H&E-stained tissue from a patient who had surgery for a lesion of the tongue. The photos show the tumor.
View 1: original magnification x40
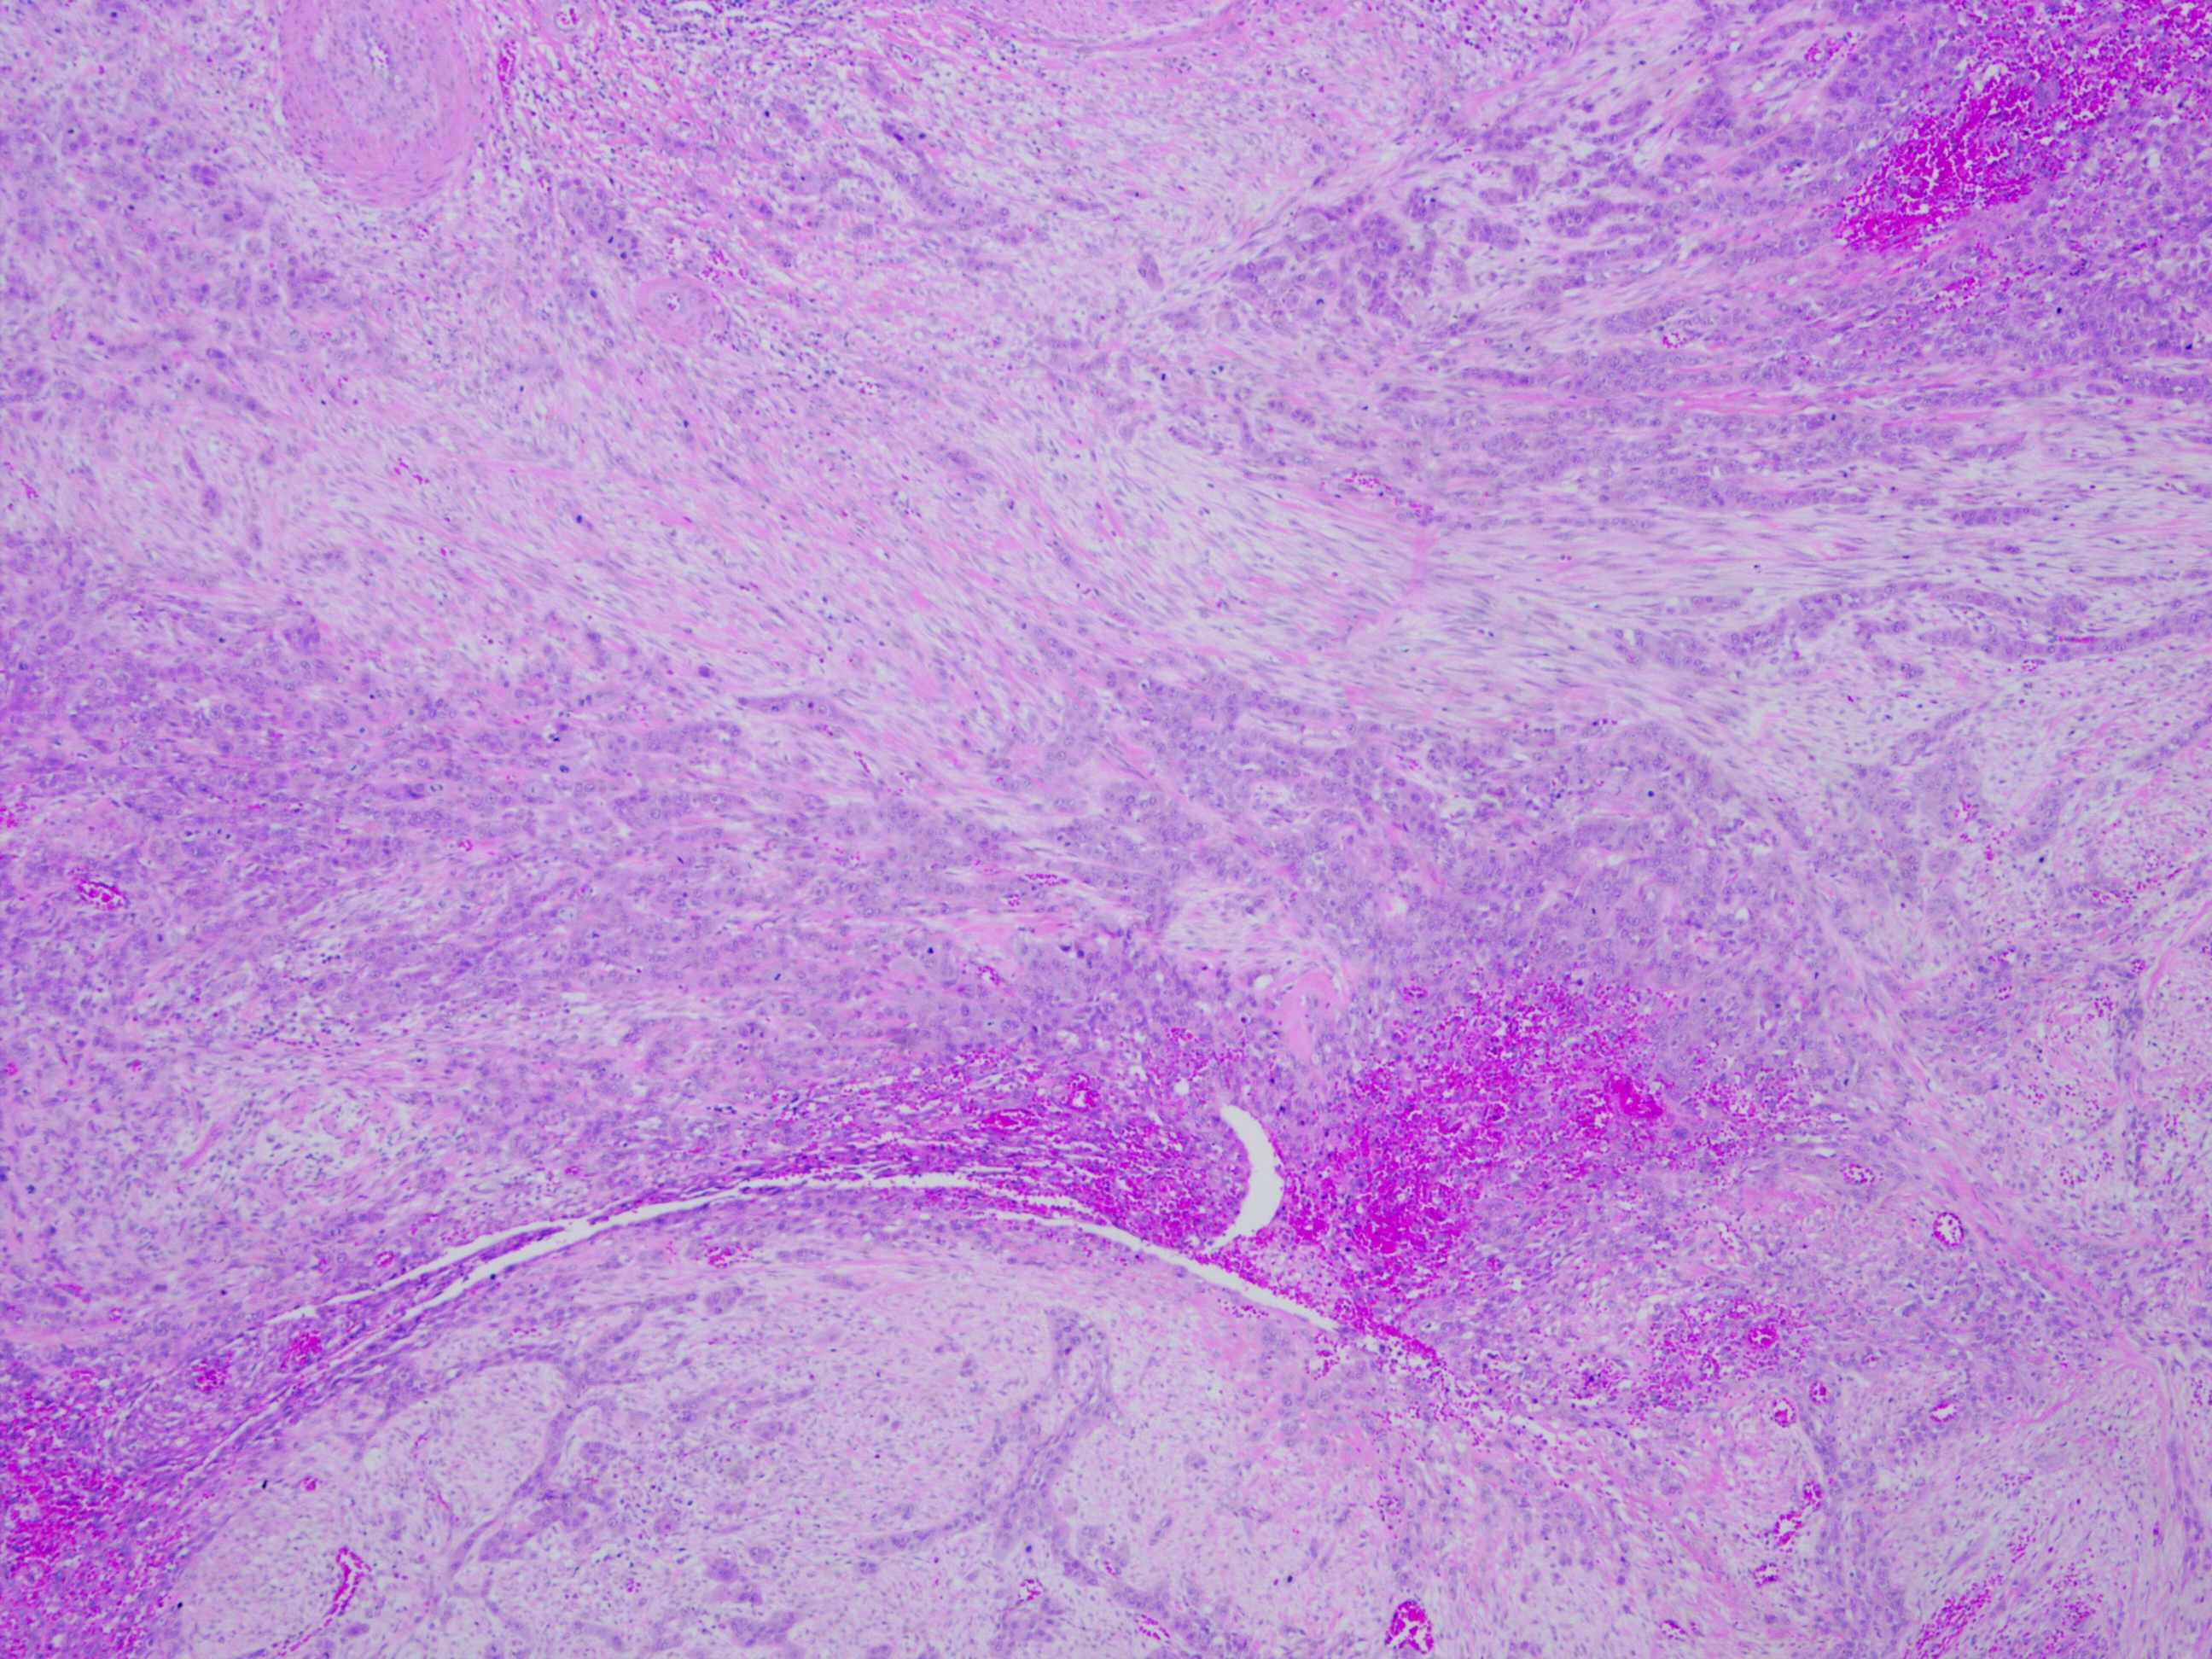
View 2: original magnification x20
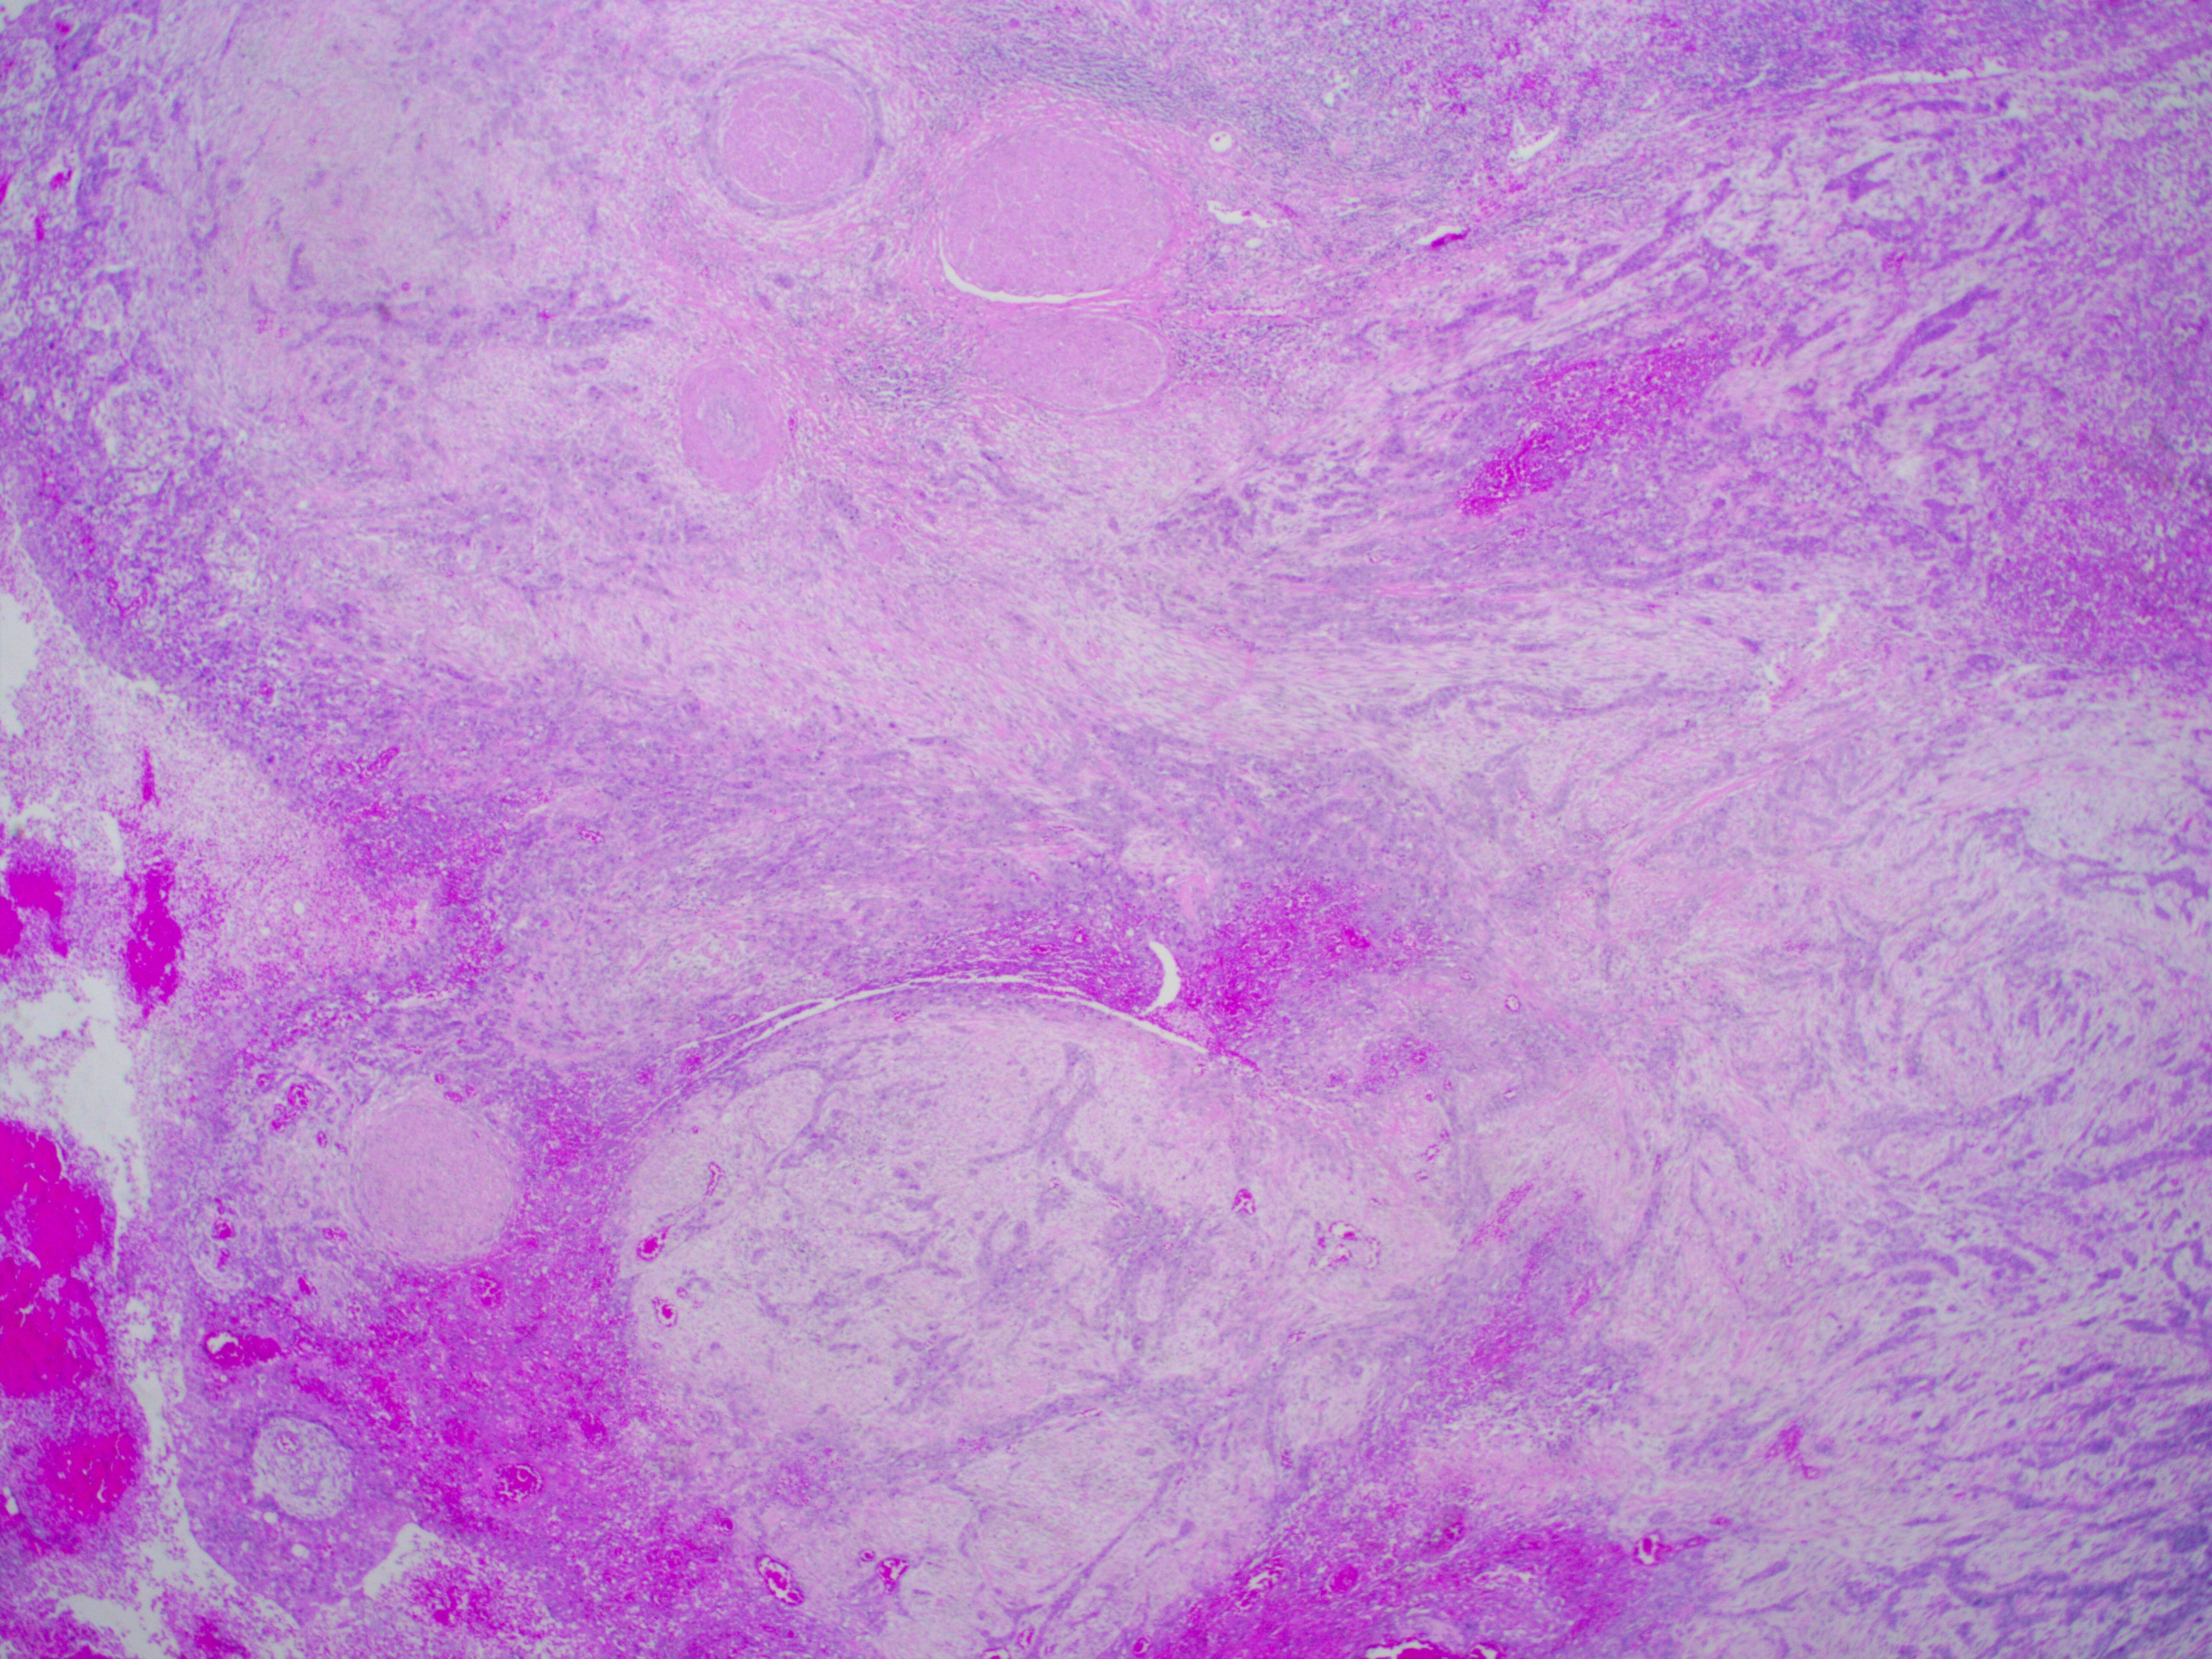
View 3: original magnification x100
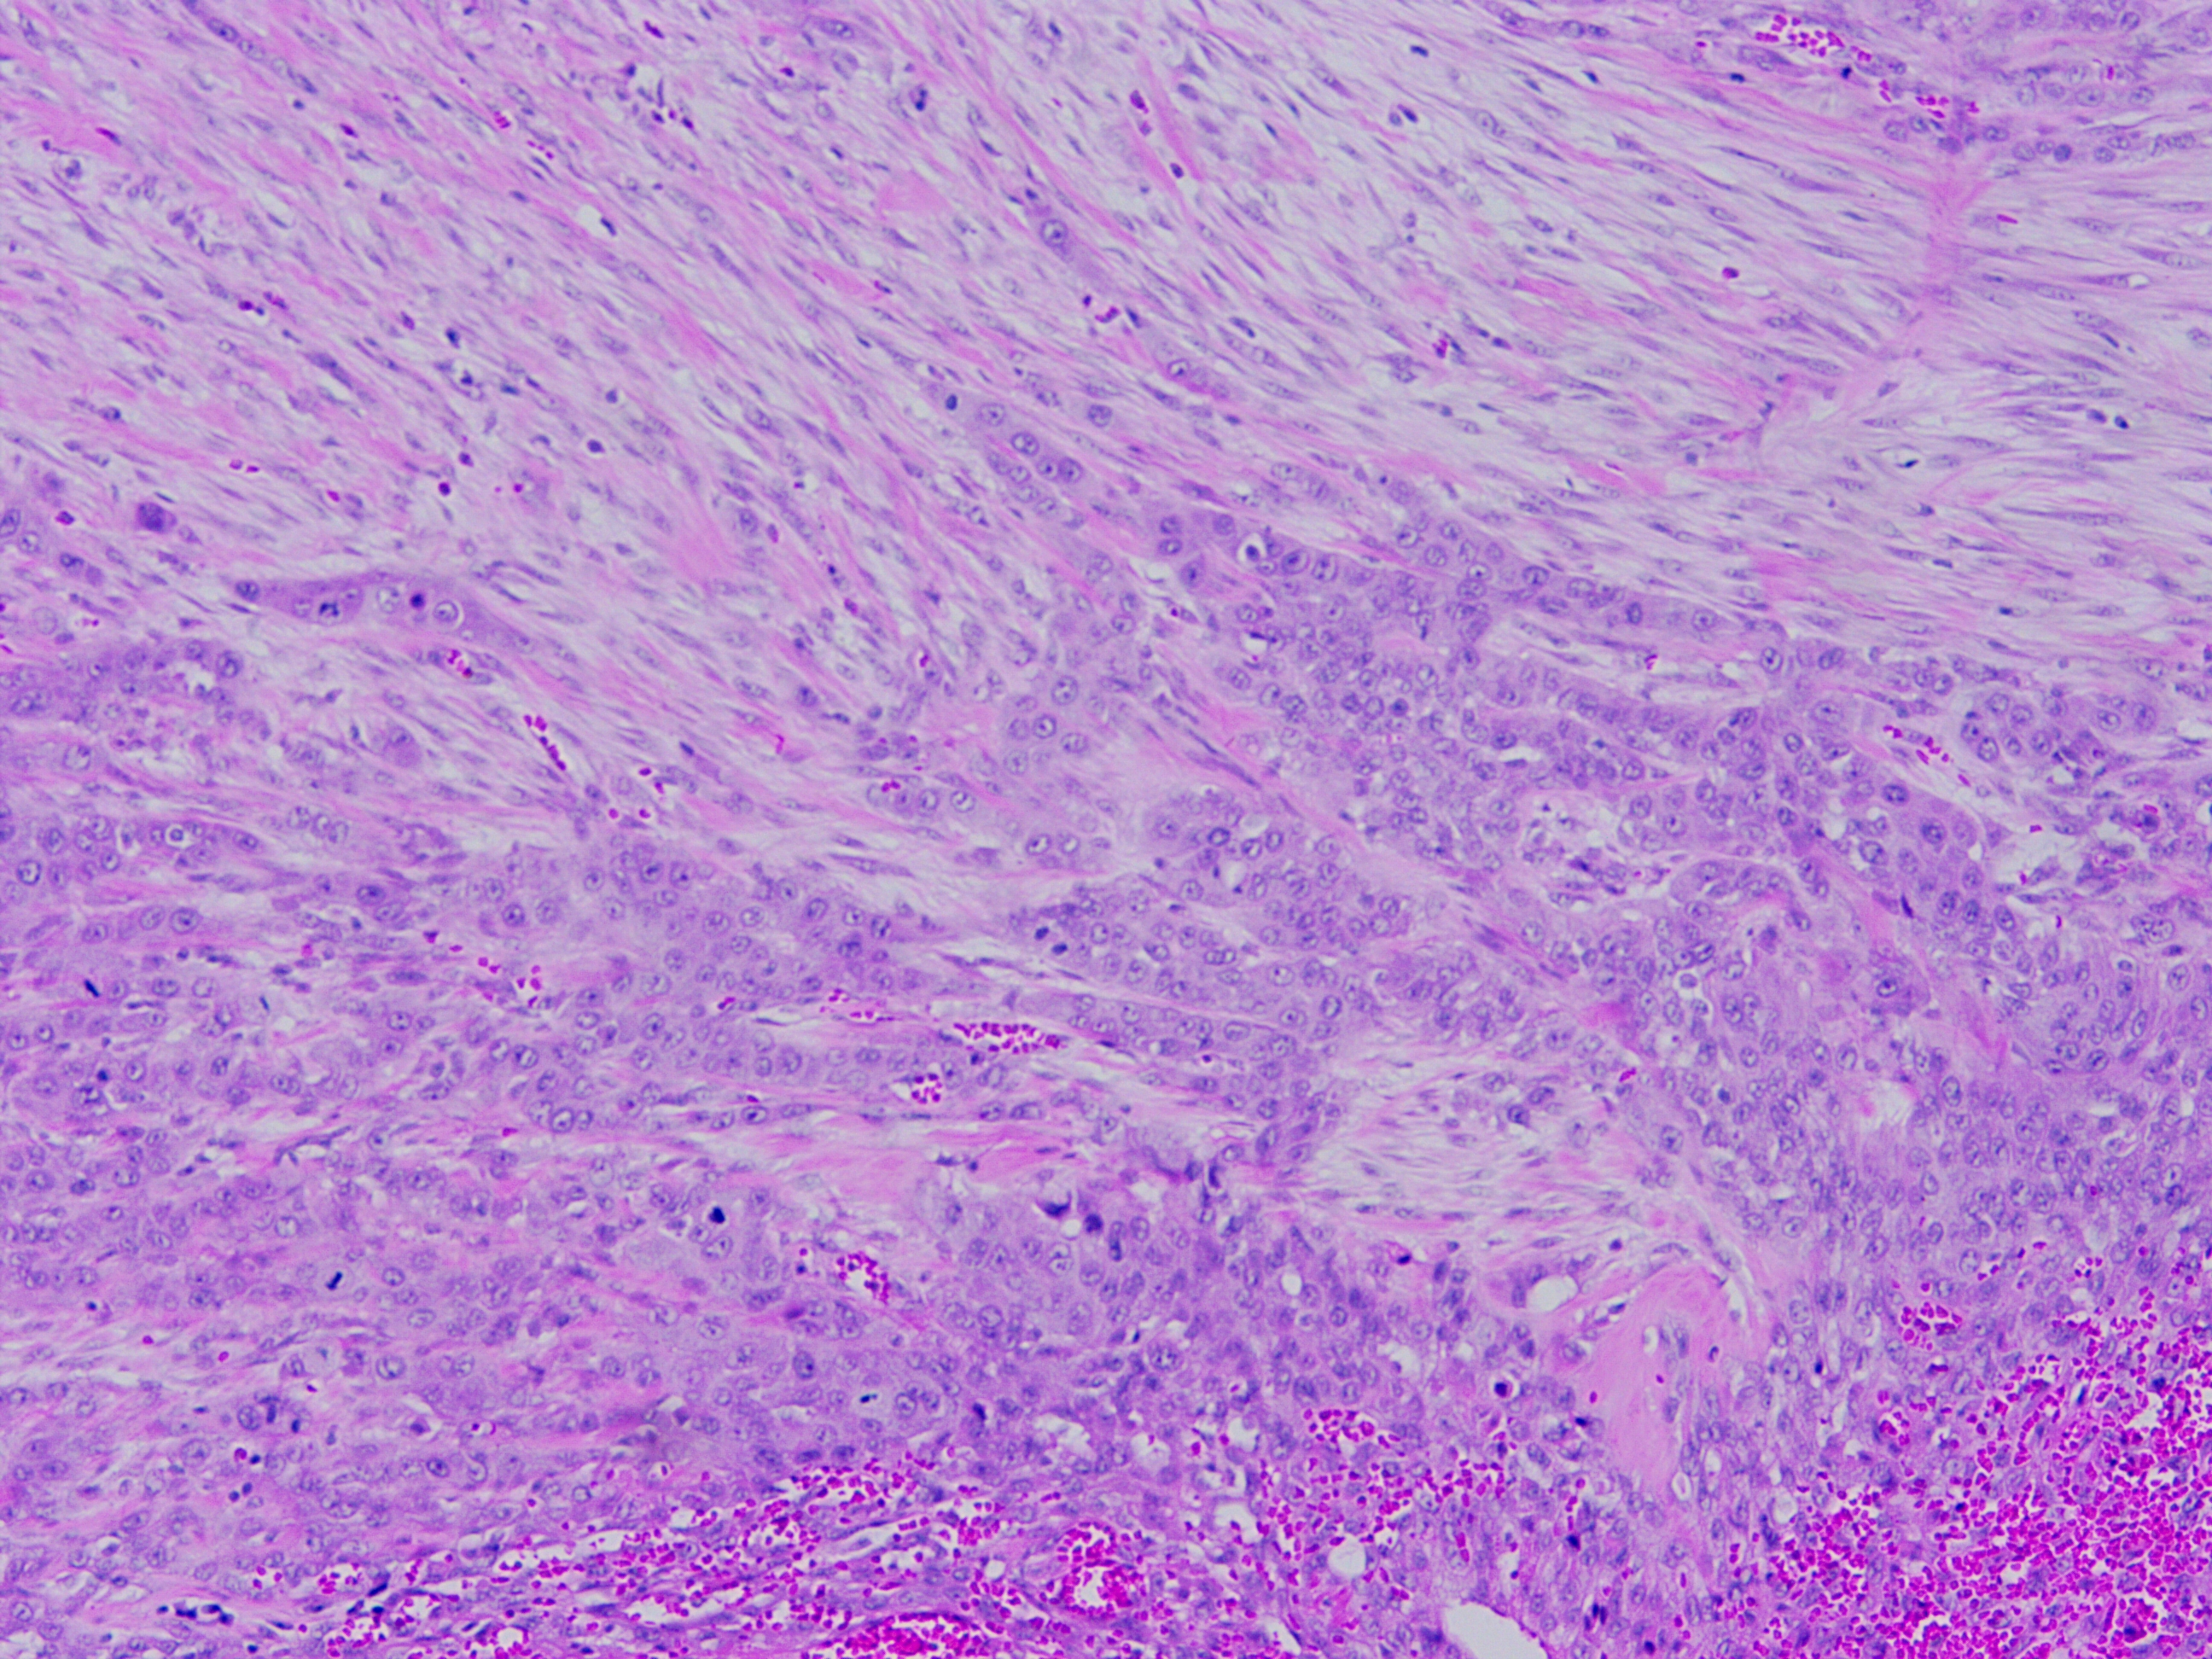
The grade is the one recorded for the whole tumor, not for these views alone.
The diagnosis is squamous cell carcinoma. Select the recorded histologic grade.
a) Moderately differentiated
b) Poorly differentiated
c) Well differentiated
Answer: b) Poorly differentiated.